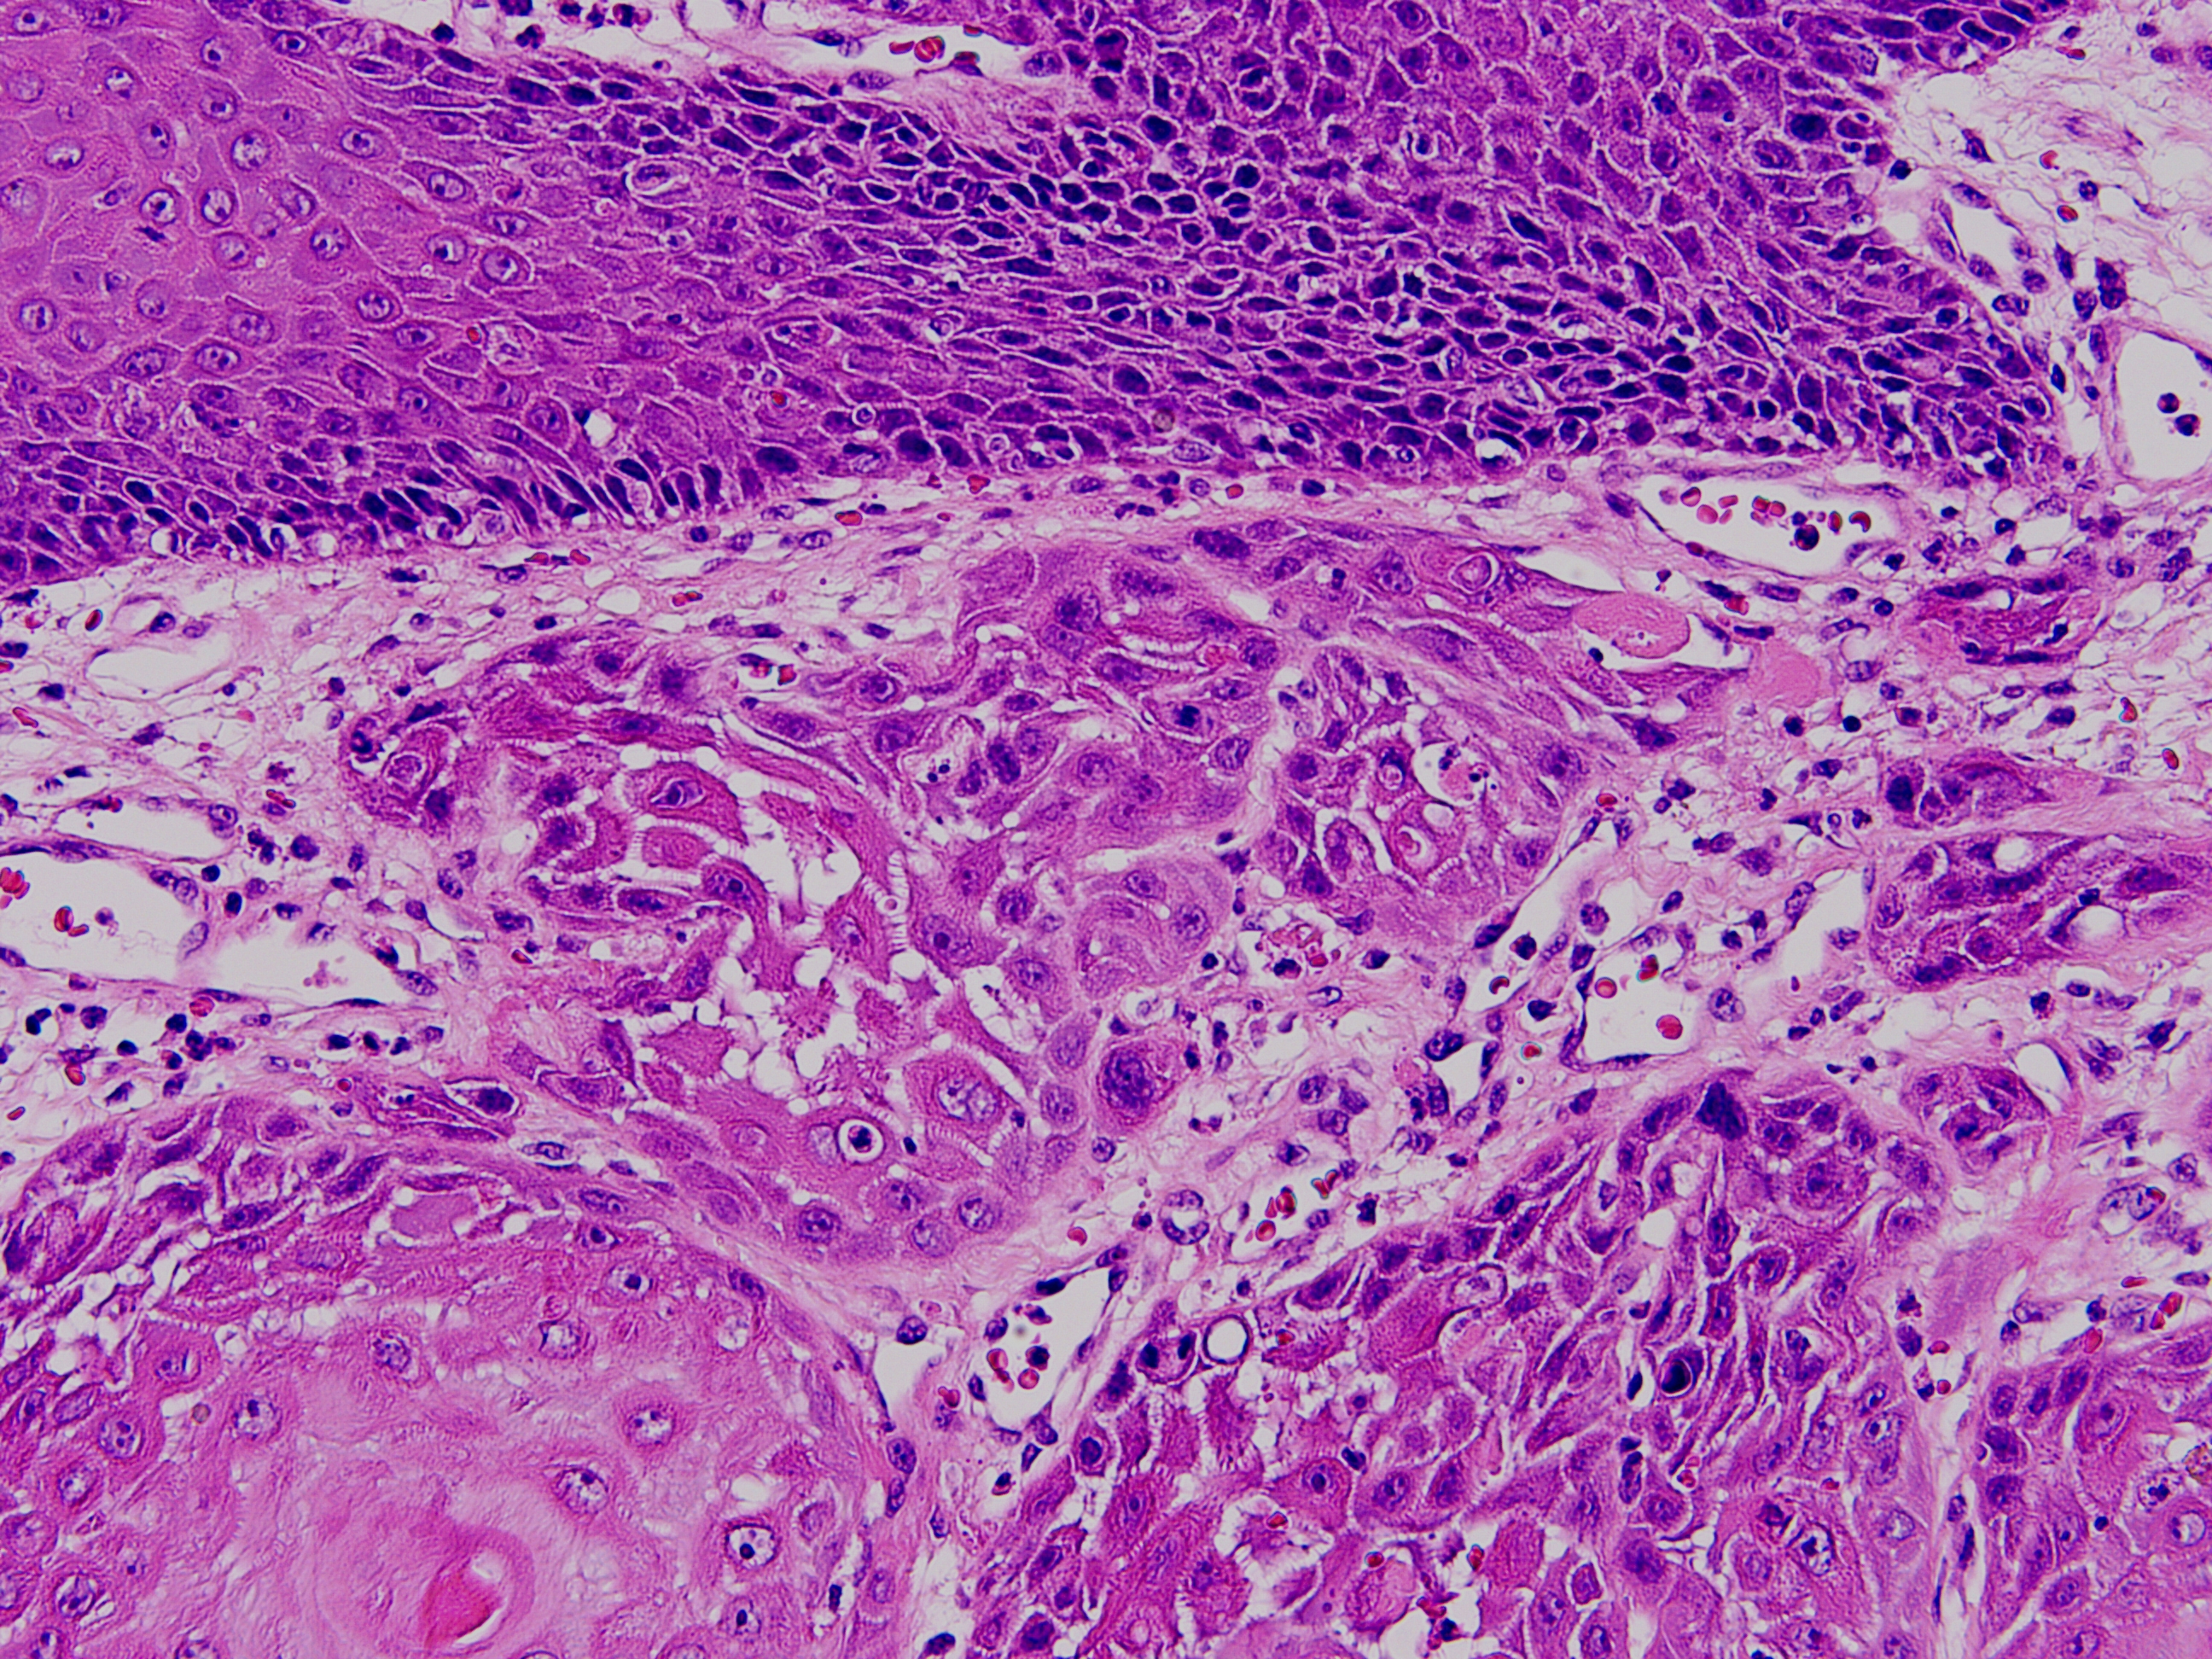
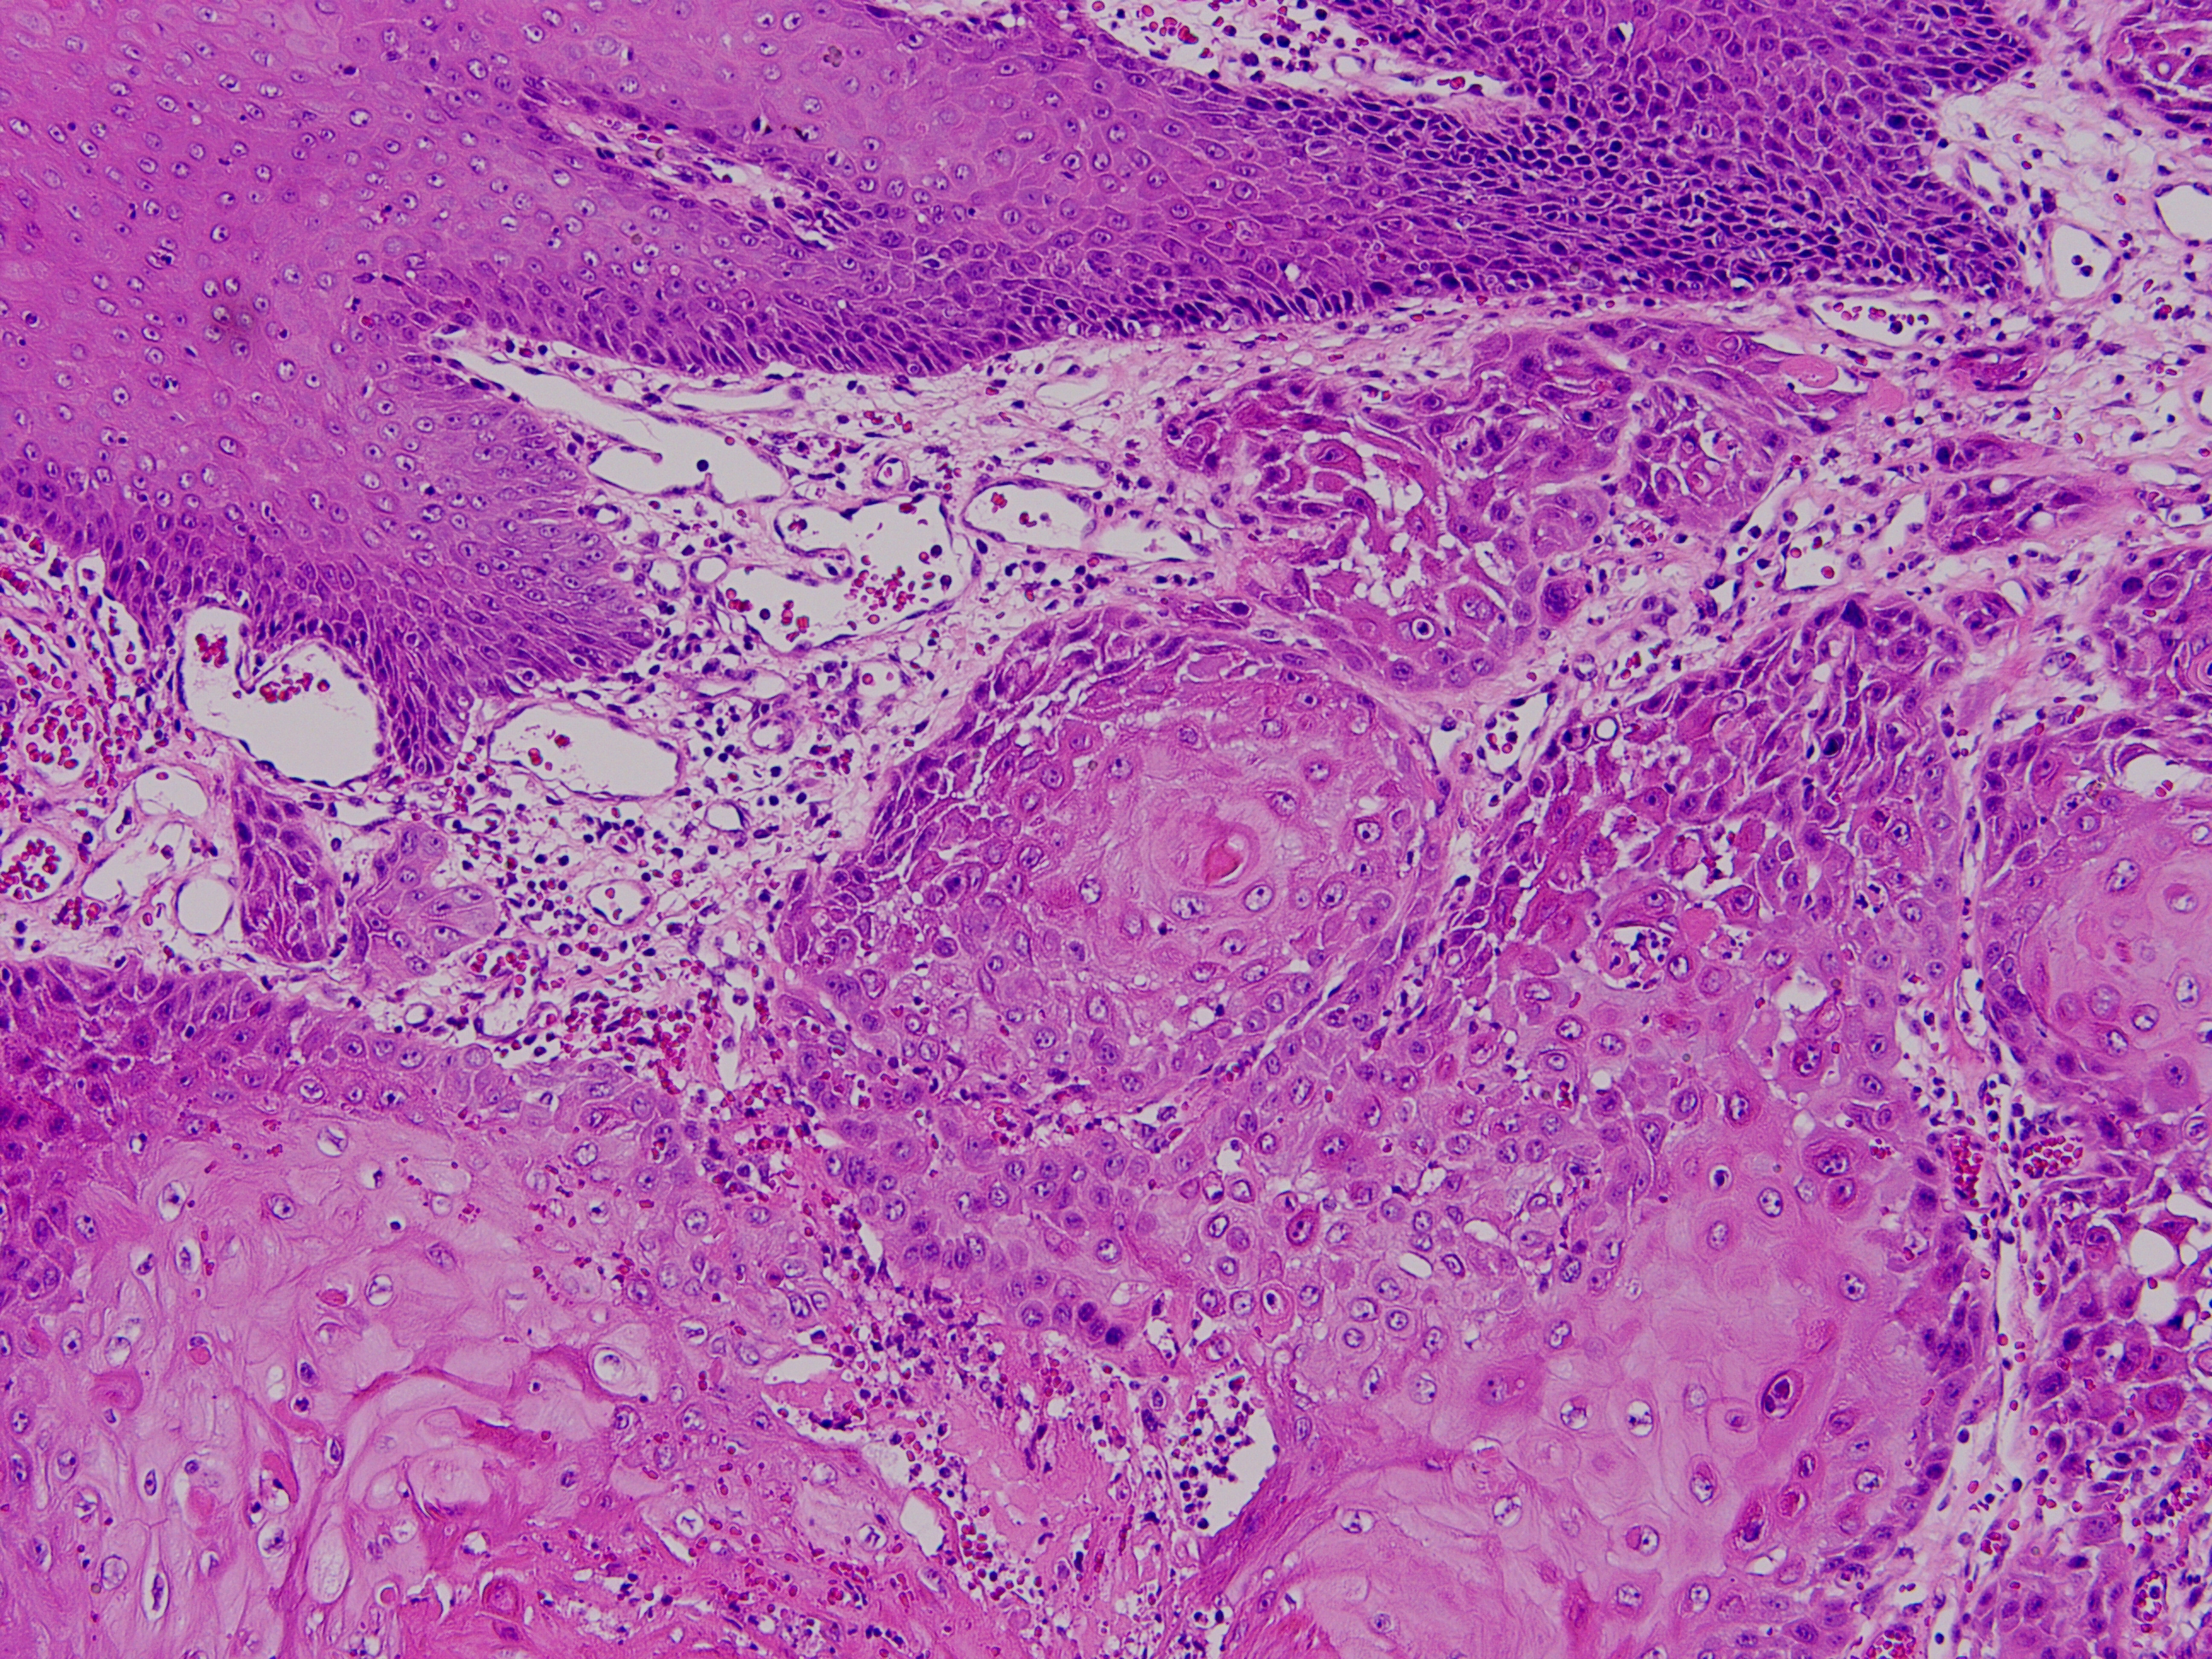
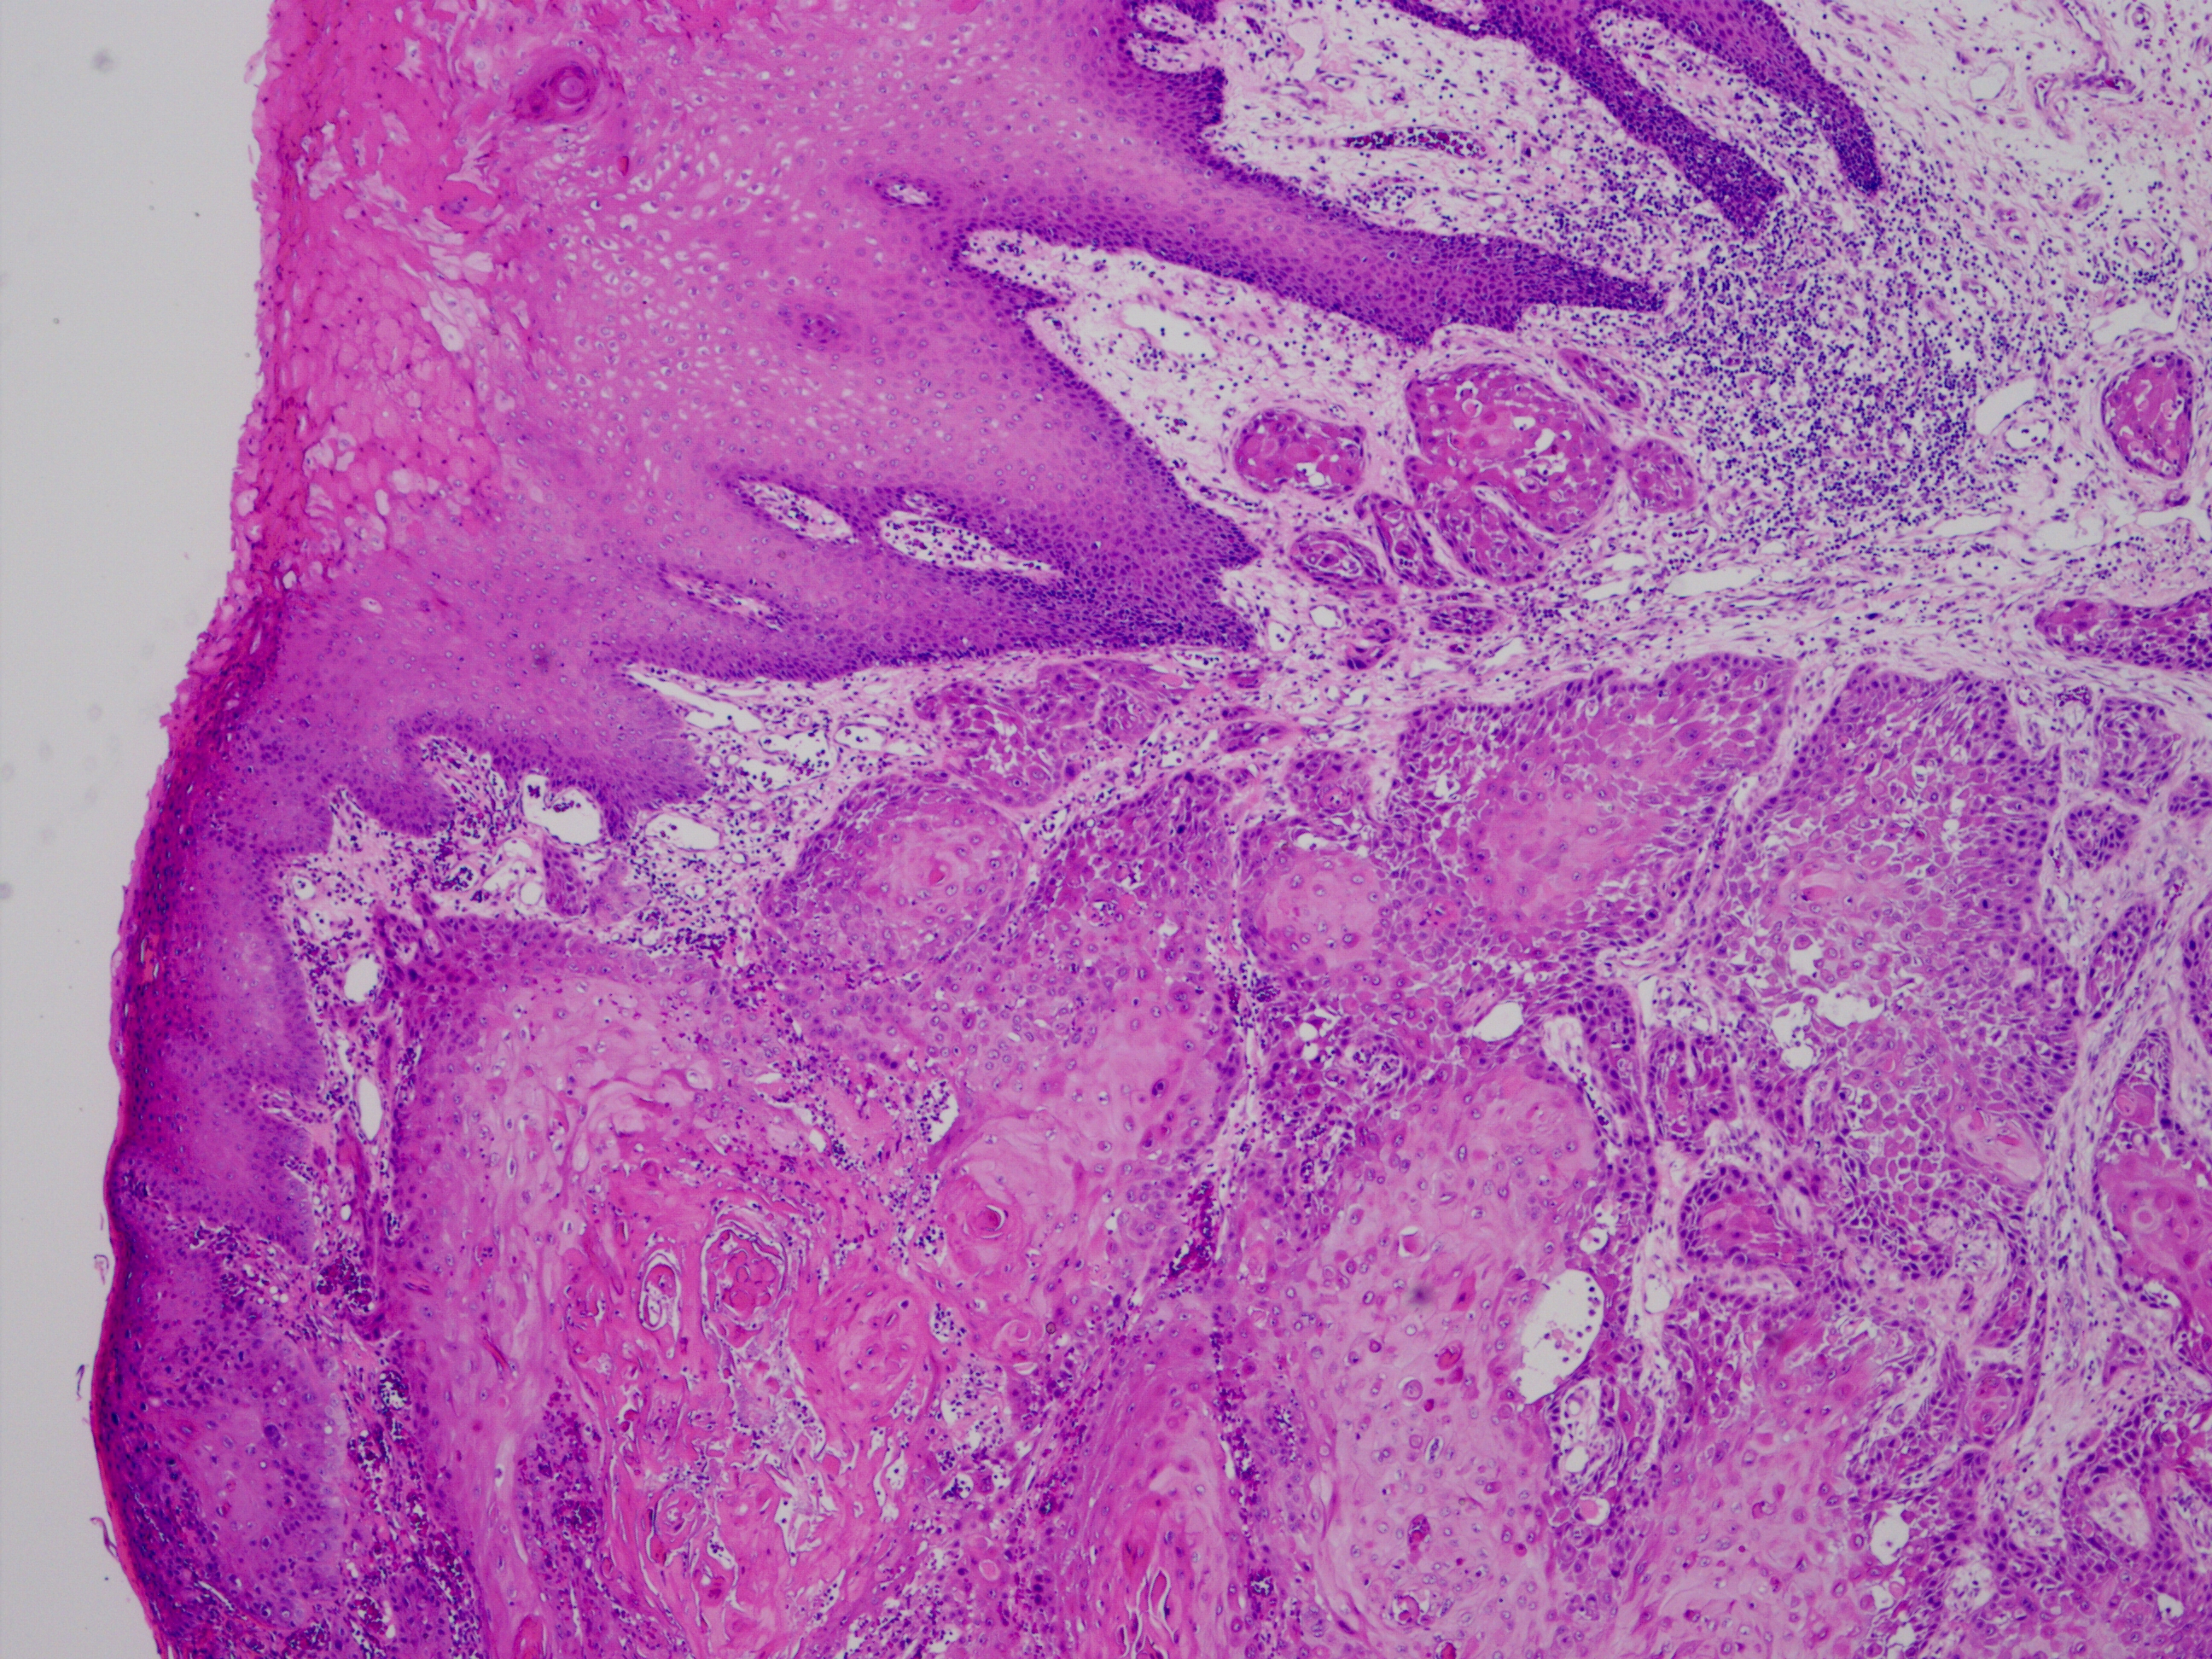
Formalin-fixed, paraffin-embedded tissue from the tongue, stained with H&E; three microscope photos from the lesion at original magnifications of x200, x100 and x40, in that order.
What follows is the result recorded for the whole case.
The tumor was diagnosed as squamous cell carcinoma, moderately differentiated.